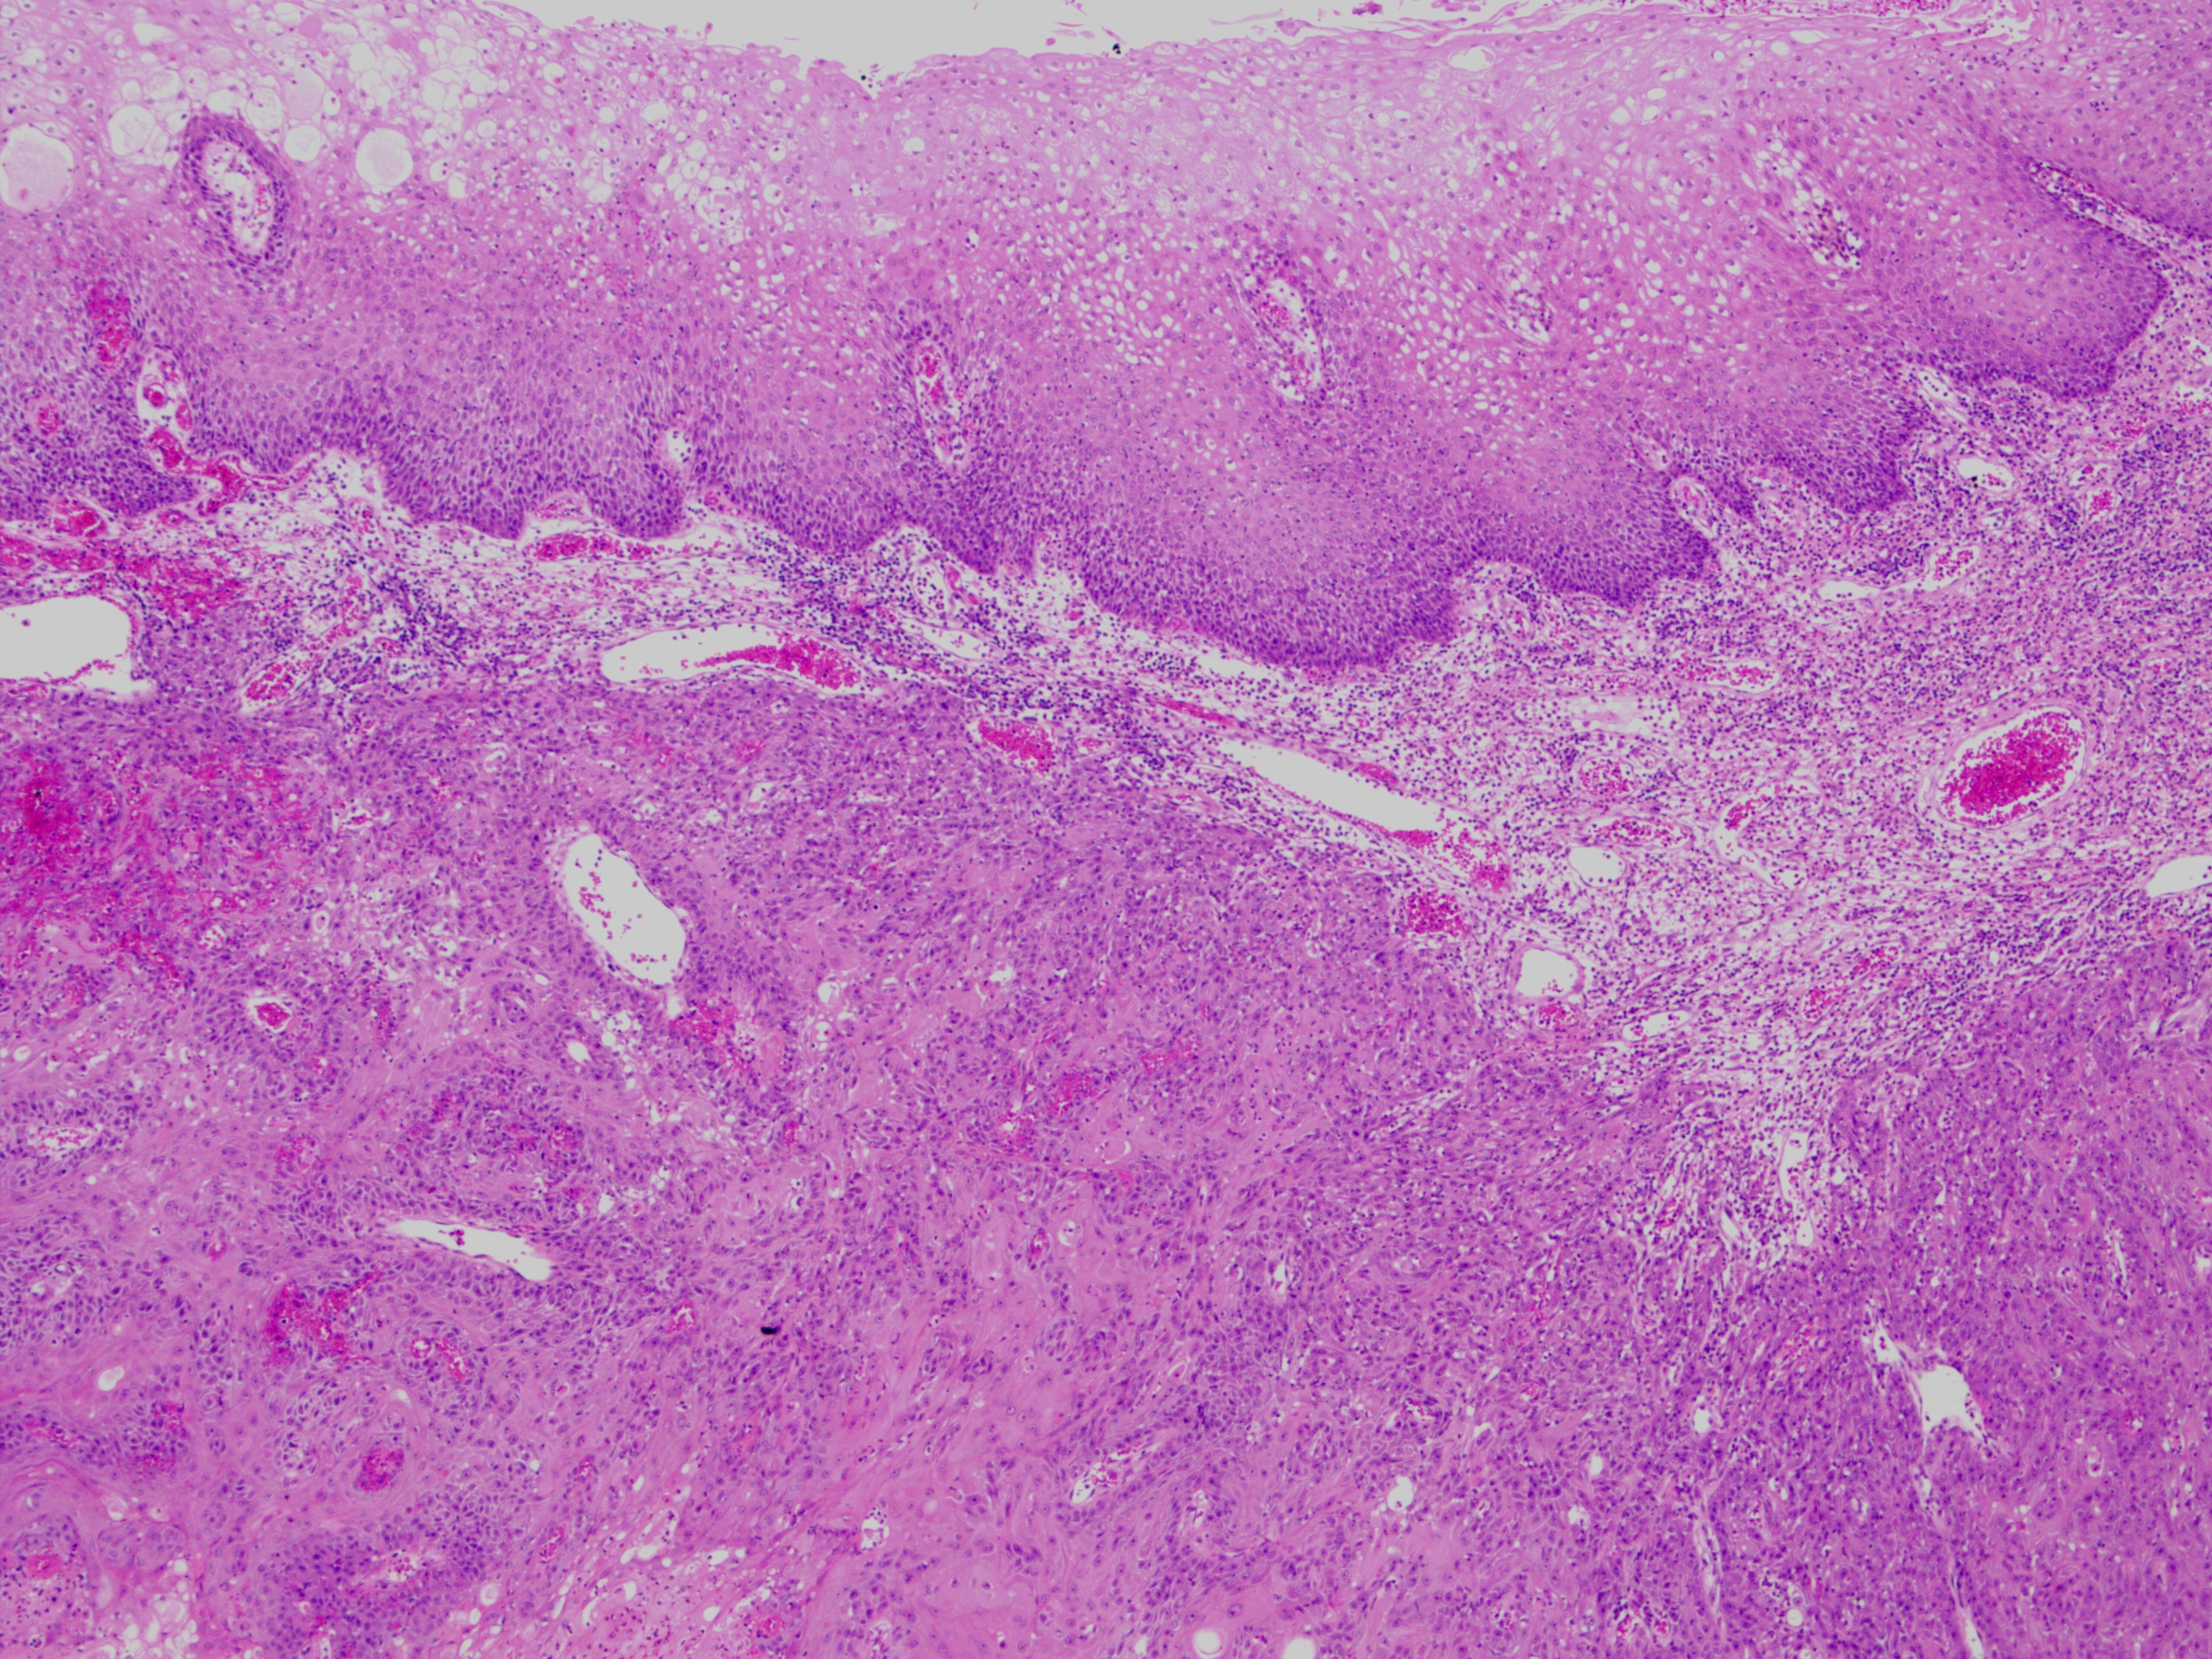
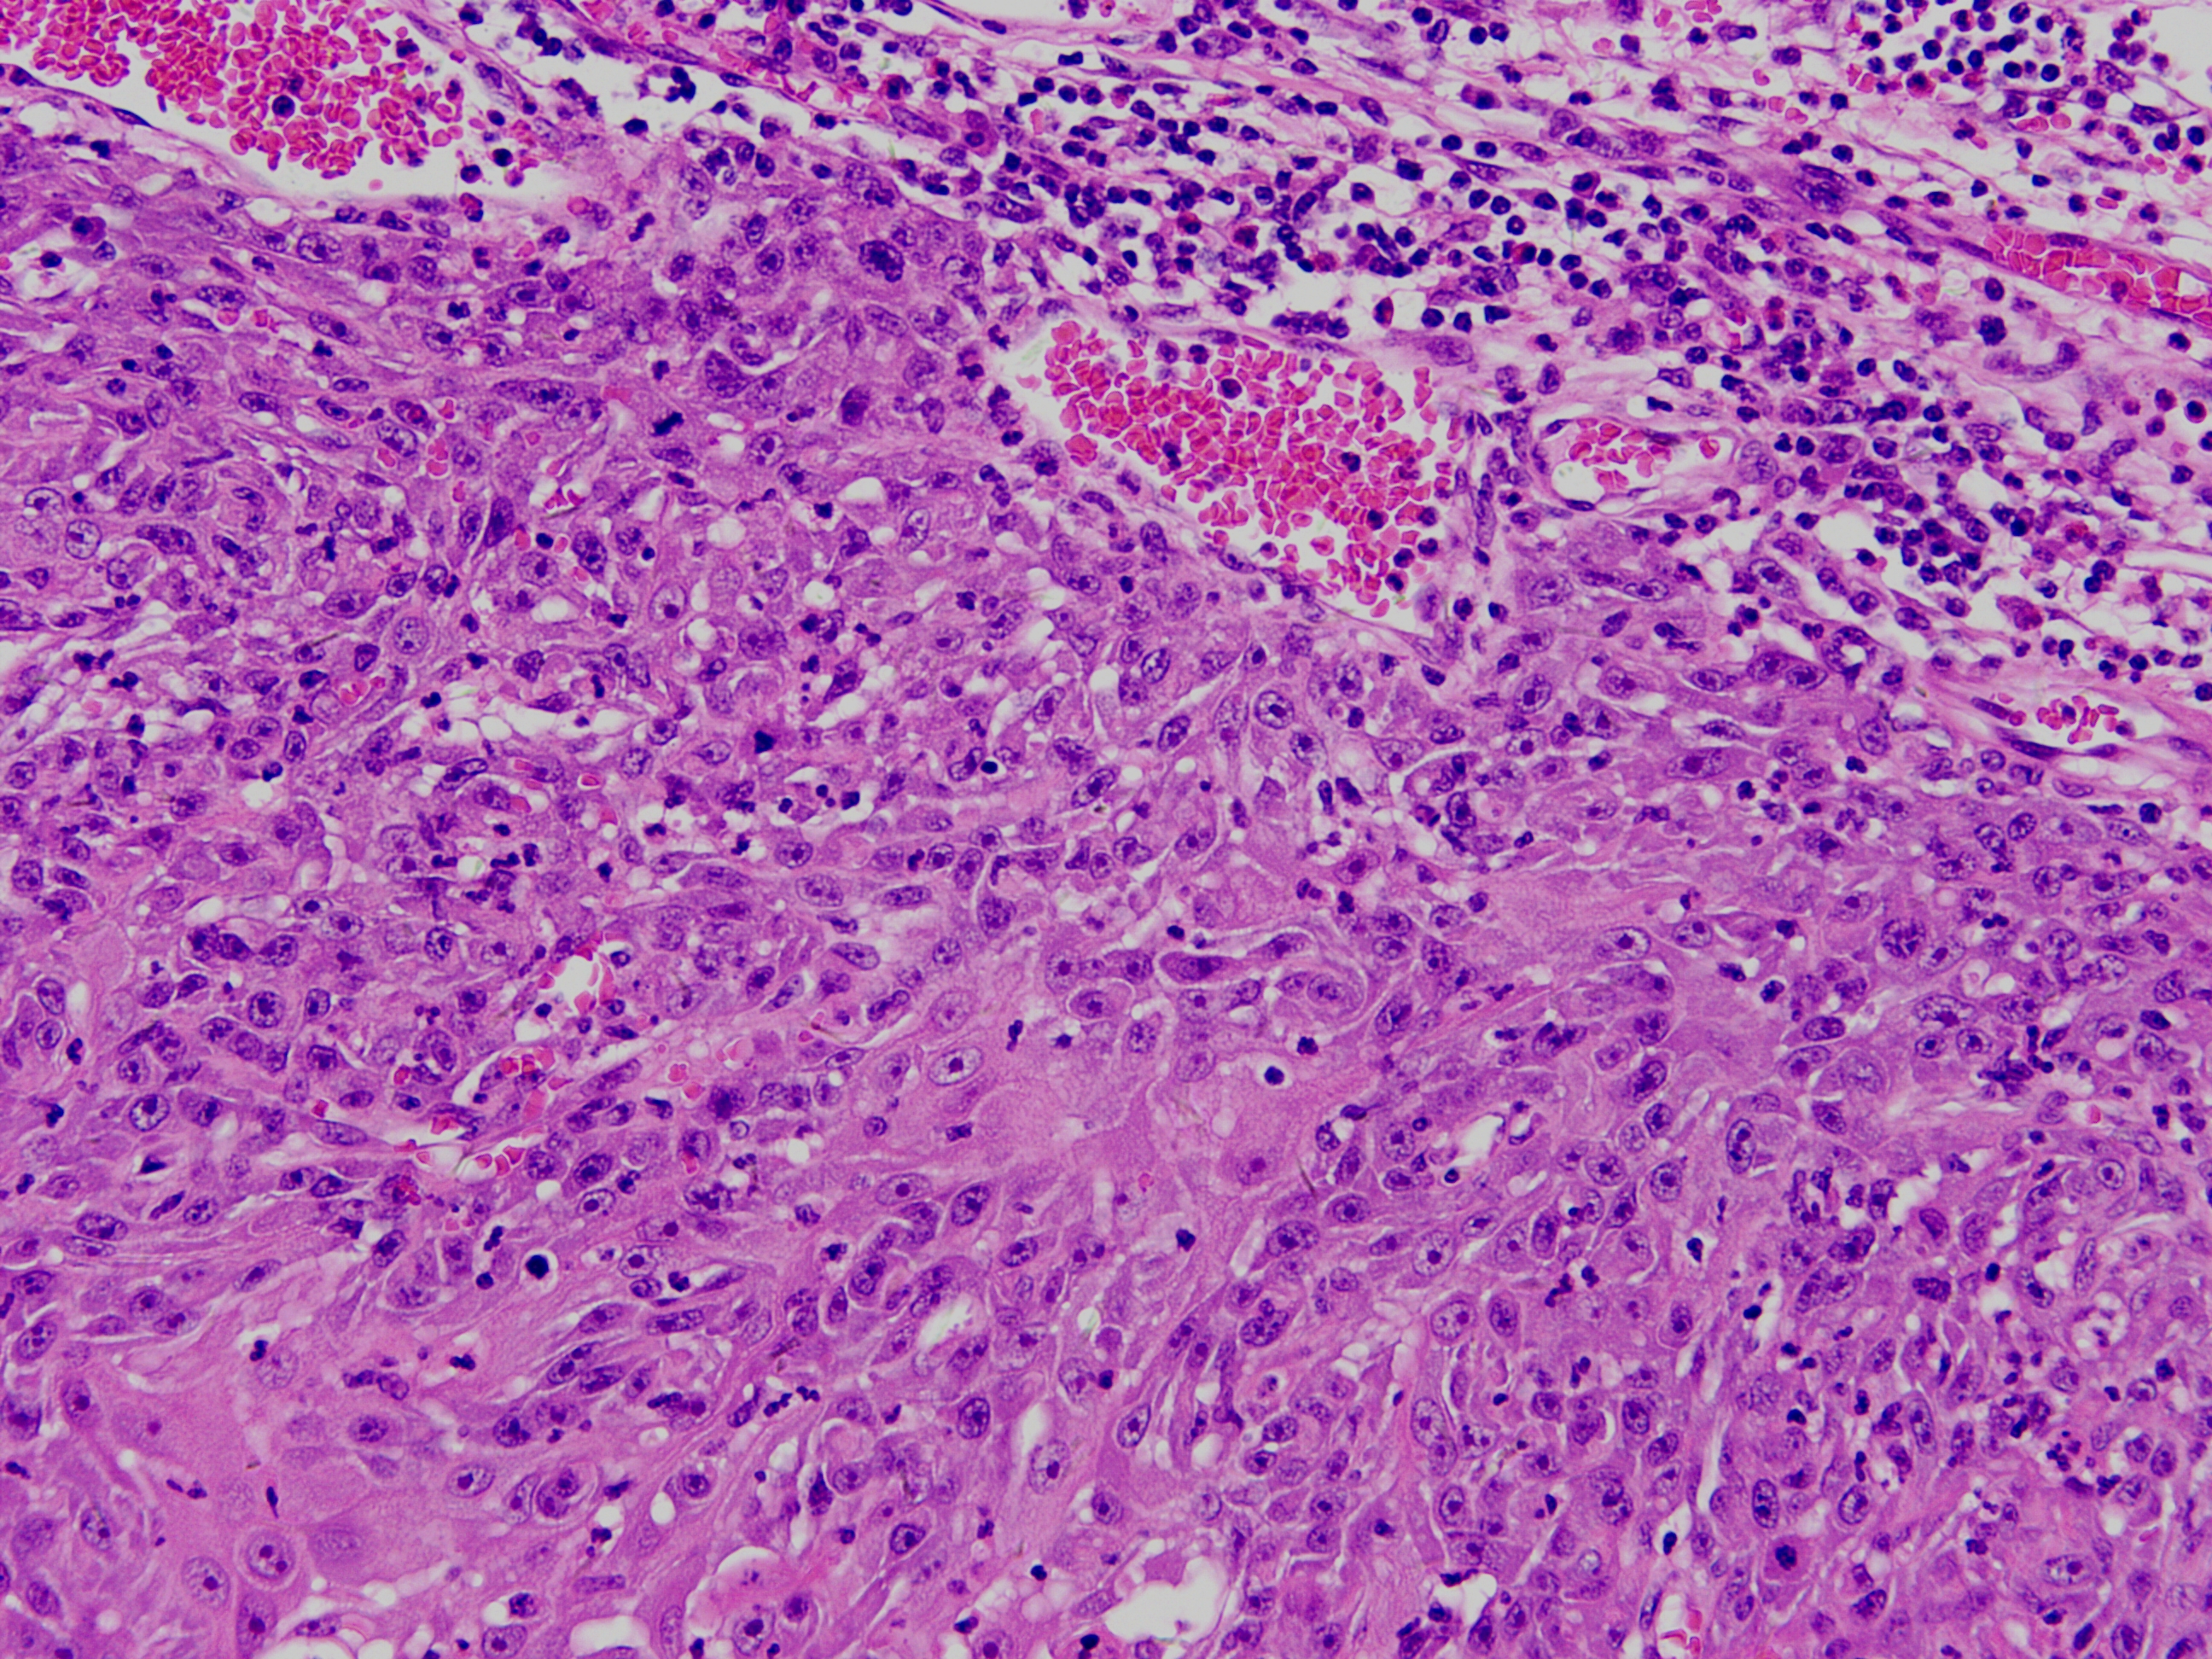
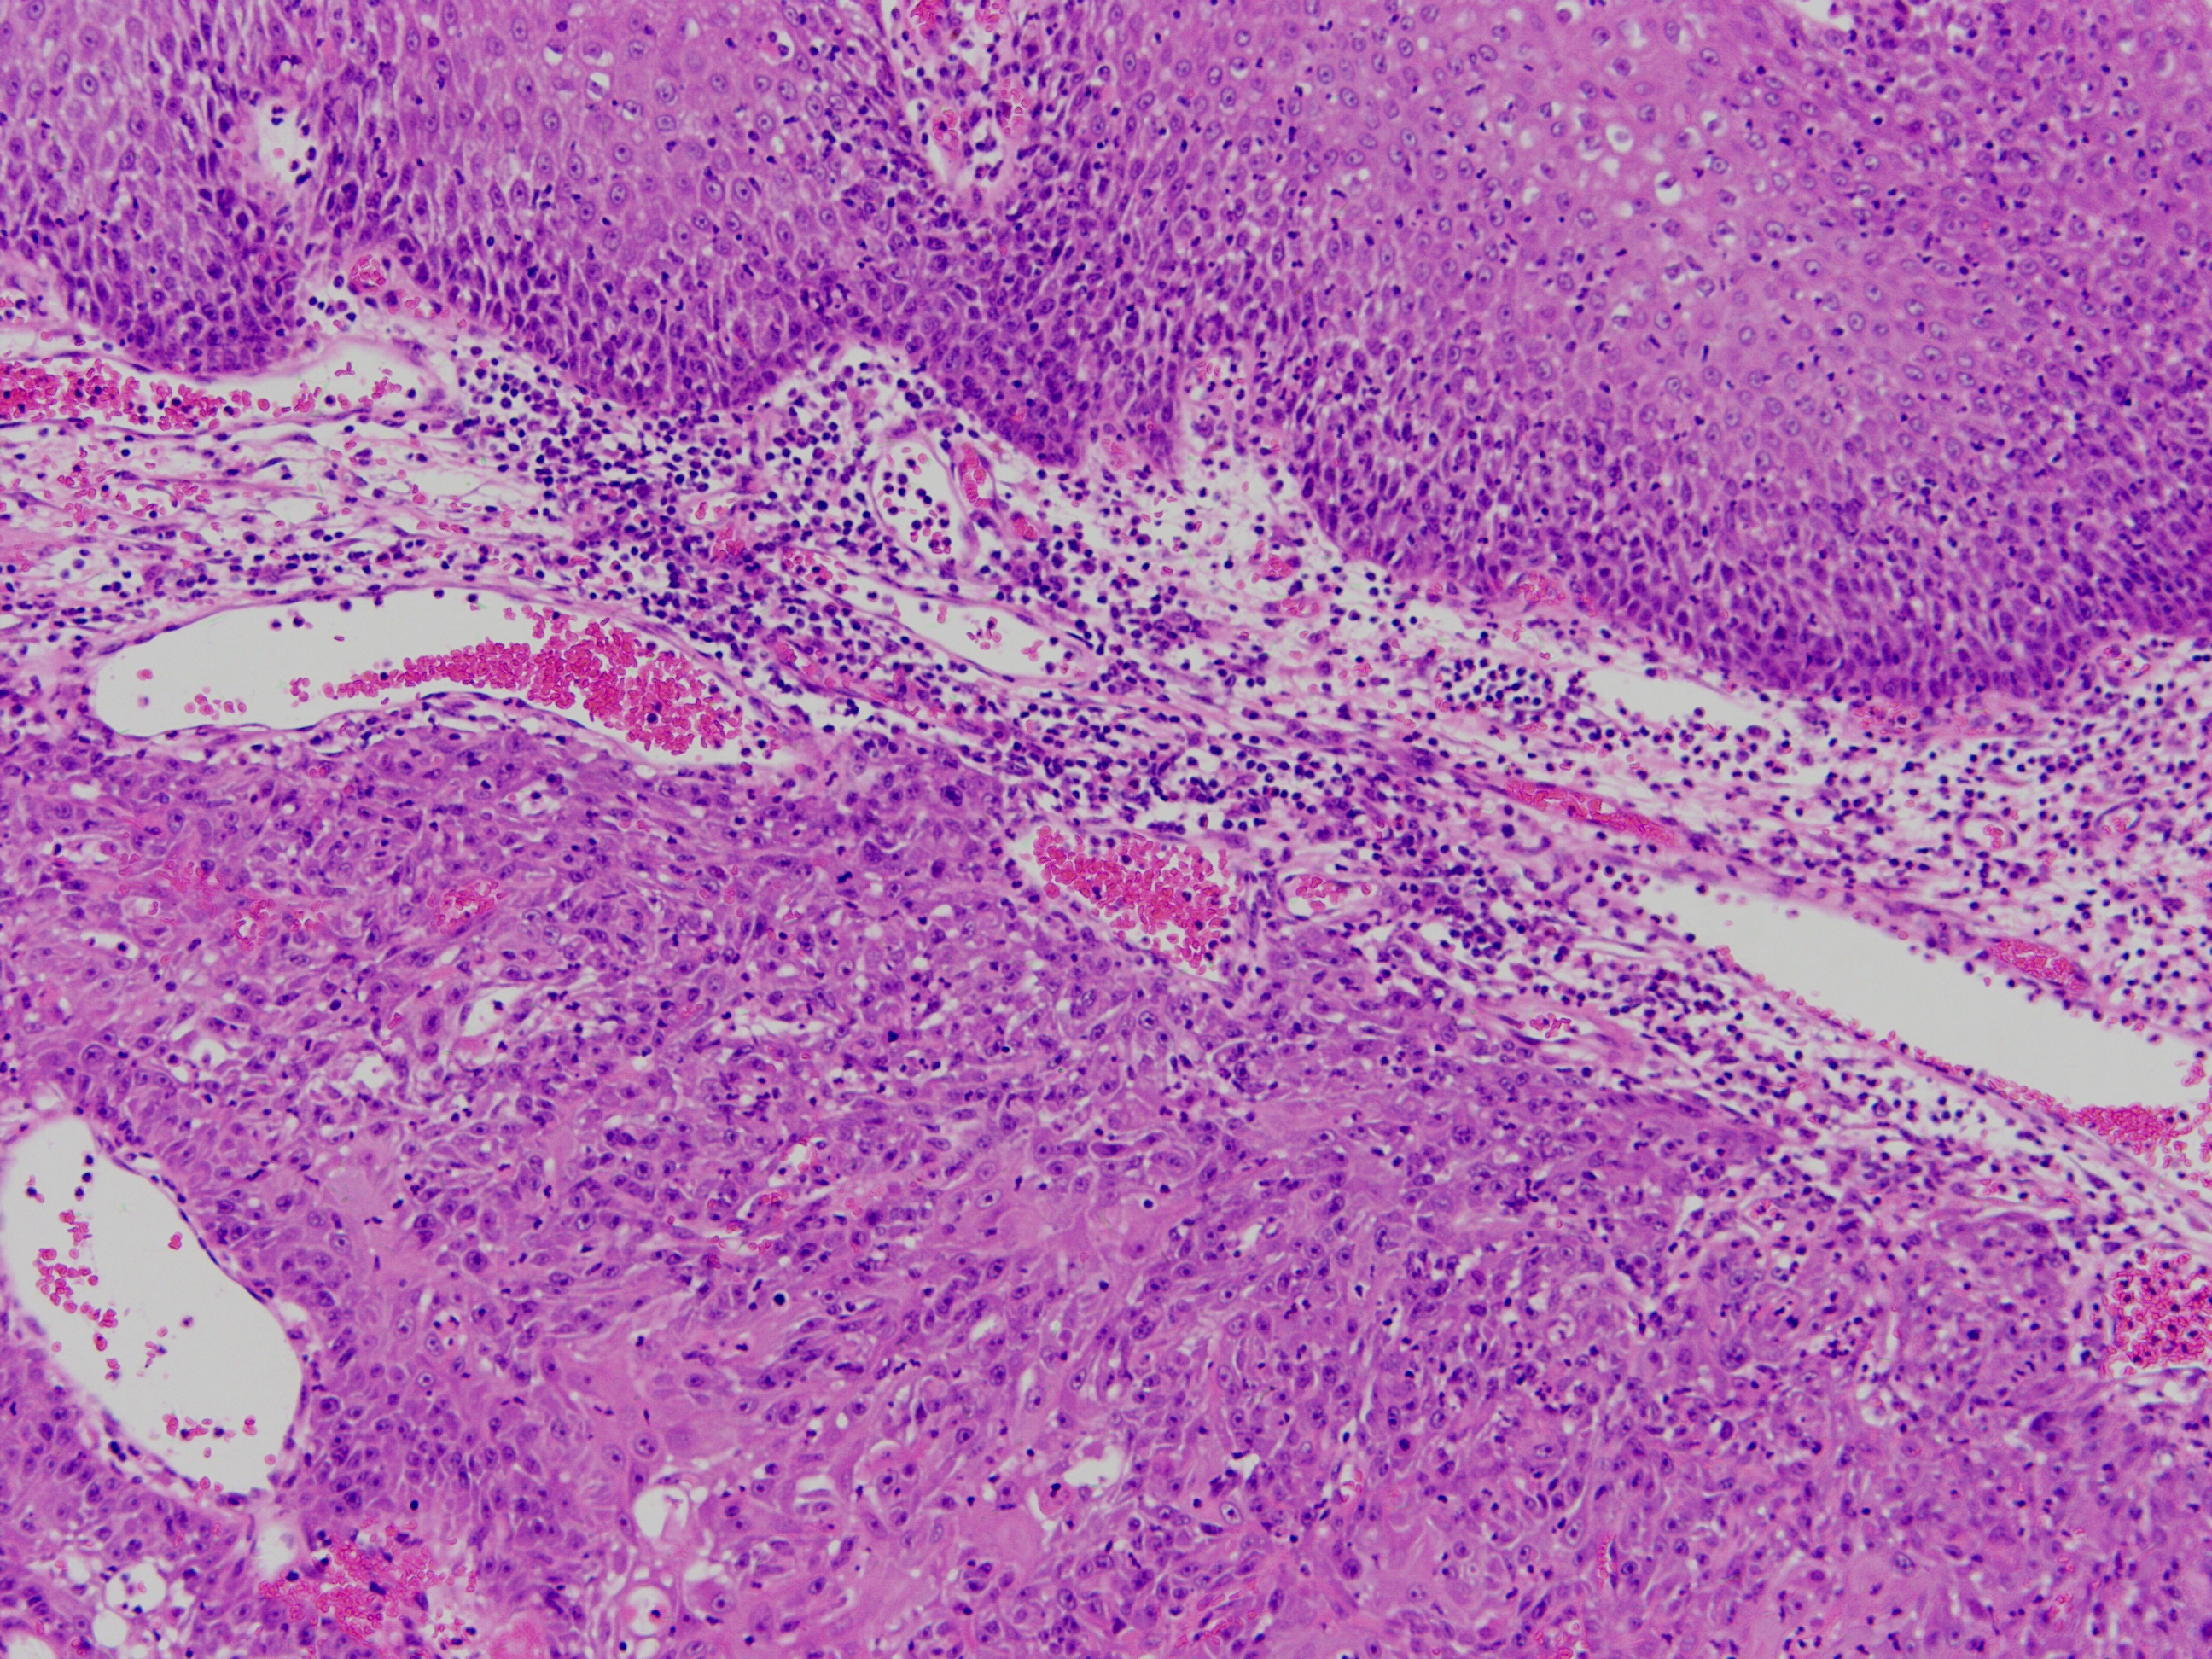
Light microscopy, hematoxylin and eosin stain, tissue from the gingiva or jaw. In view is the tumor at total magnifications of 40×, 200× and 100×, in that order.
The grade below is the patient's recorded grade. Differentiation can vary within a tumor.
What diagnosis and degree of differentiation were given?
Moderately differentiated squamous cell carcinoma (G2).